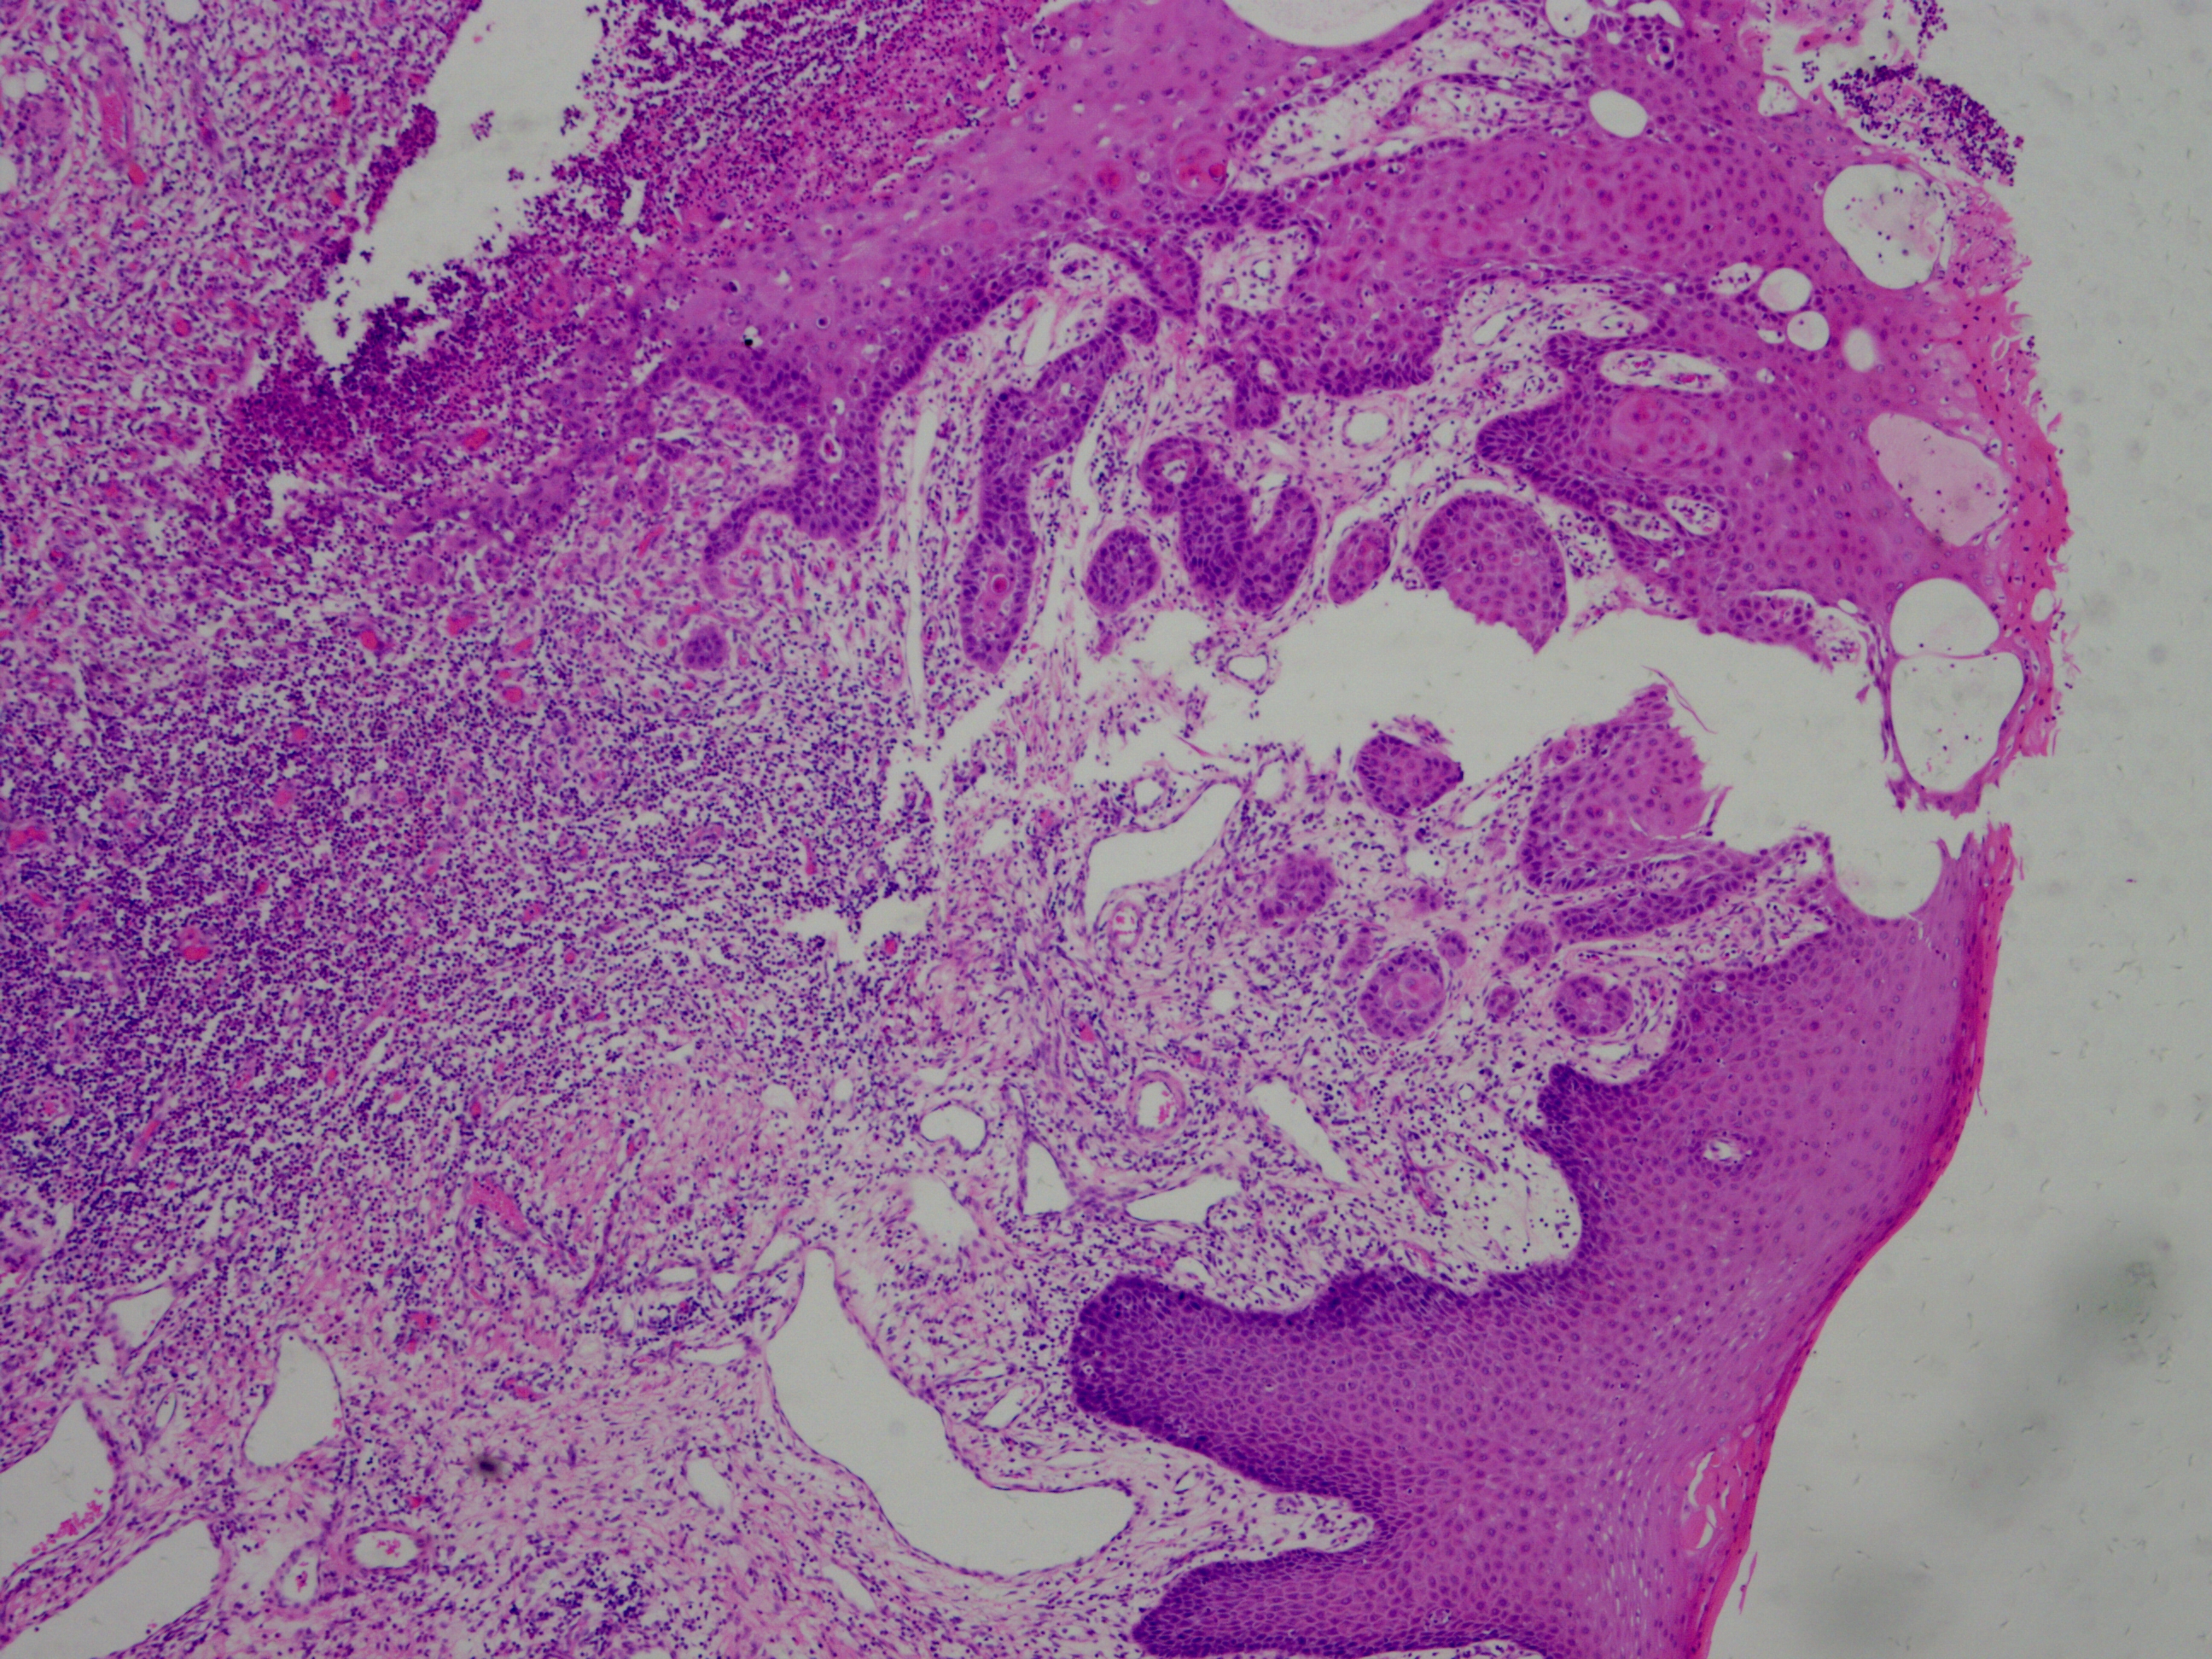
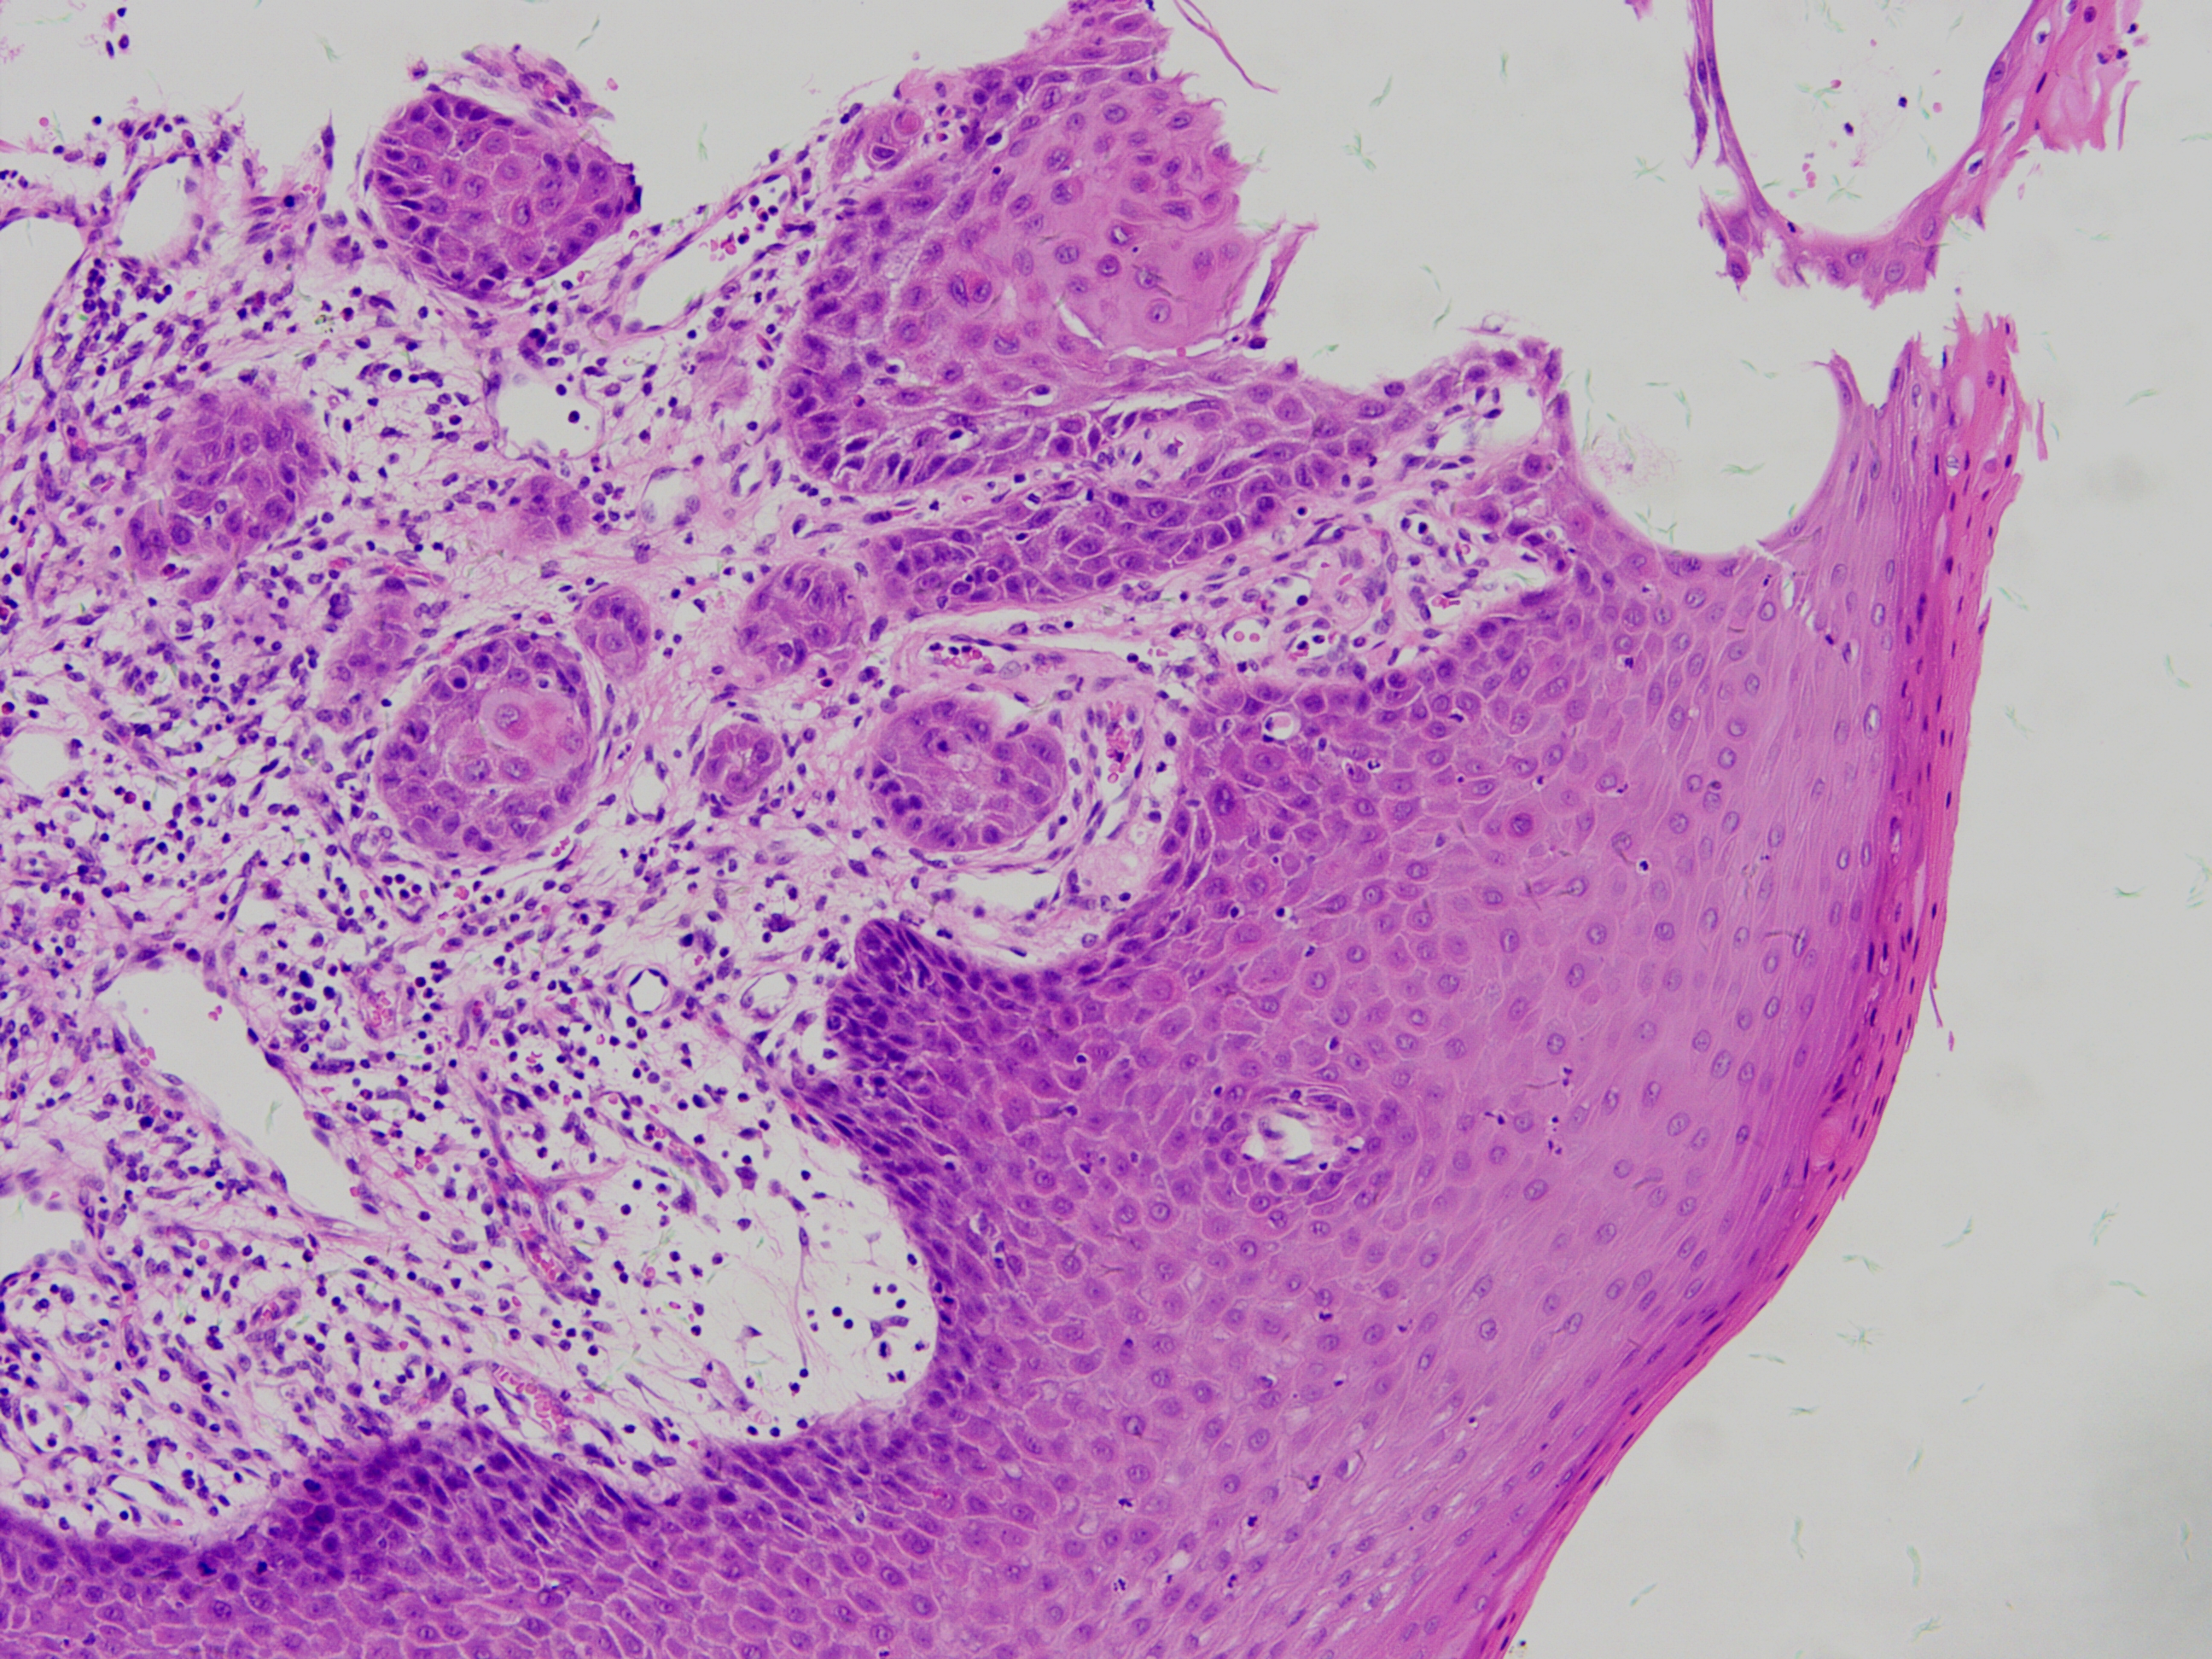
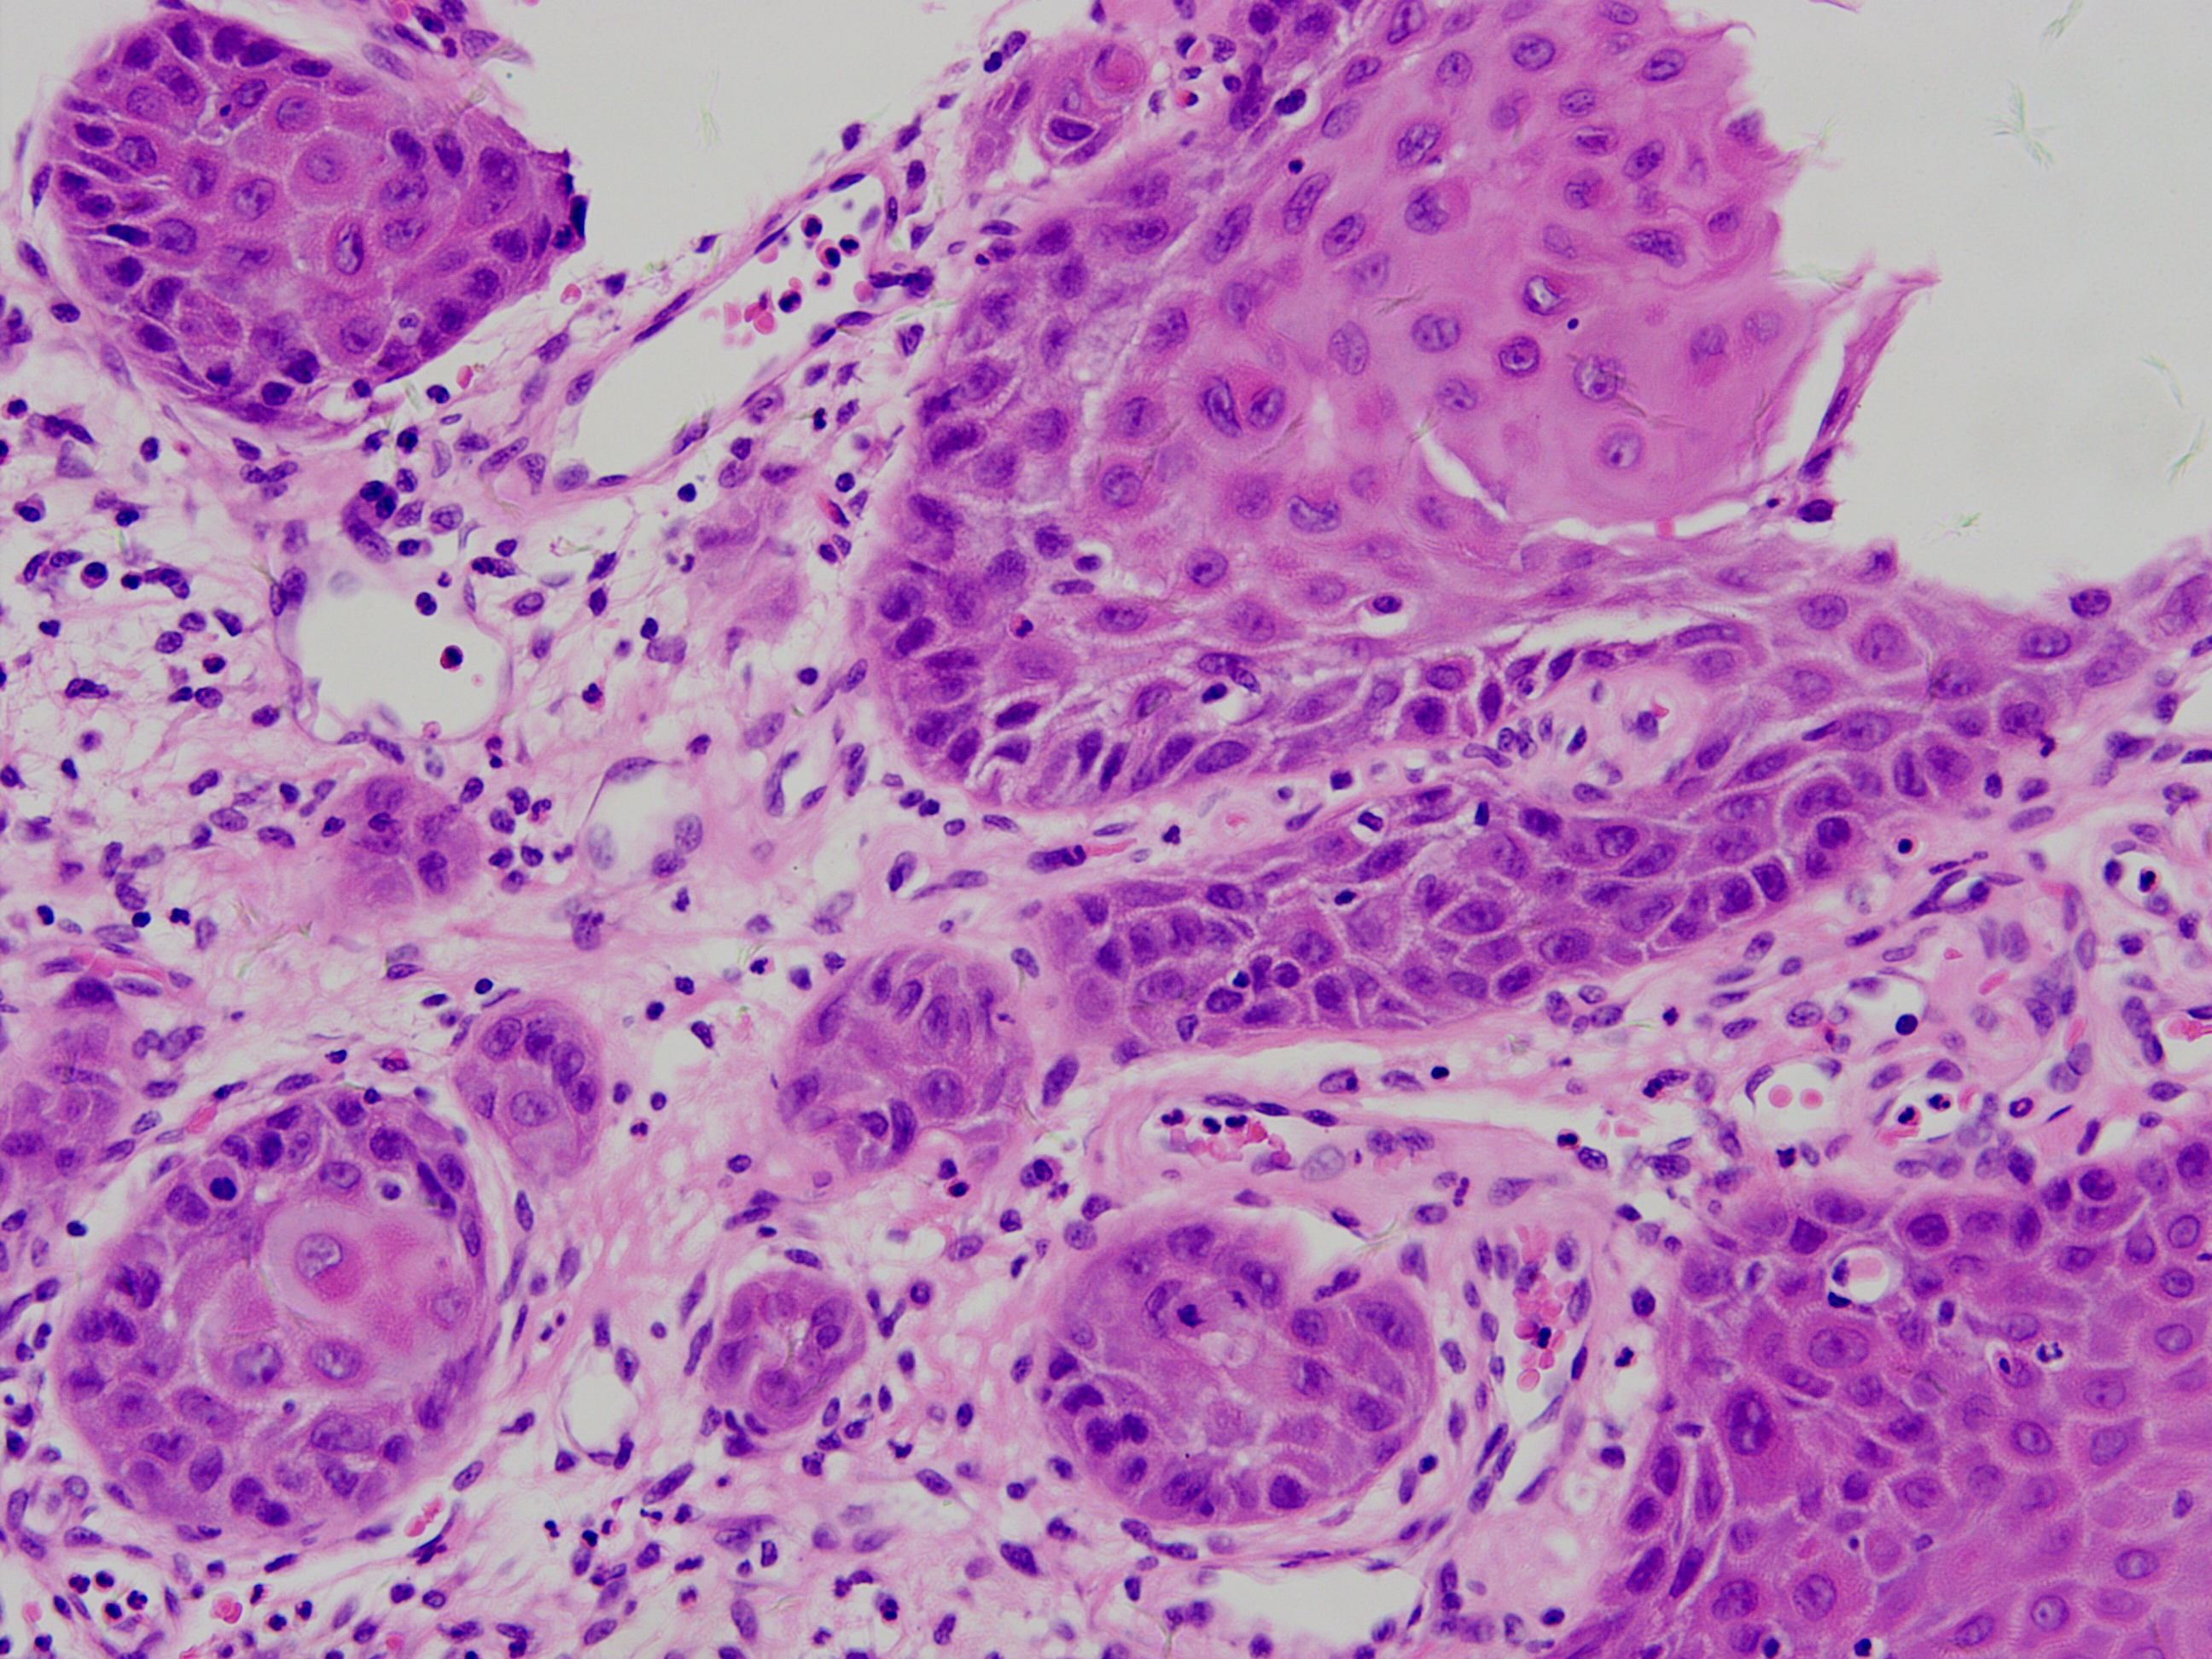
Formalin-fixed, paraffin-embedded tissue from the tongue, stained with H&E; three microscope photos from the lesion at original magnifications of x40, x100 and x200, in that order.
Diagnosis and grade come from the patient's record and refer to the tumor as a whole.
{"diagnosis": "squamous cell carcinoma", "differentiation": "moderately differentiated"}